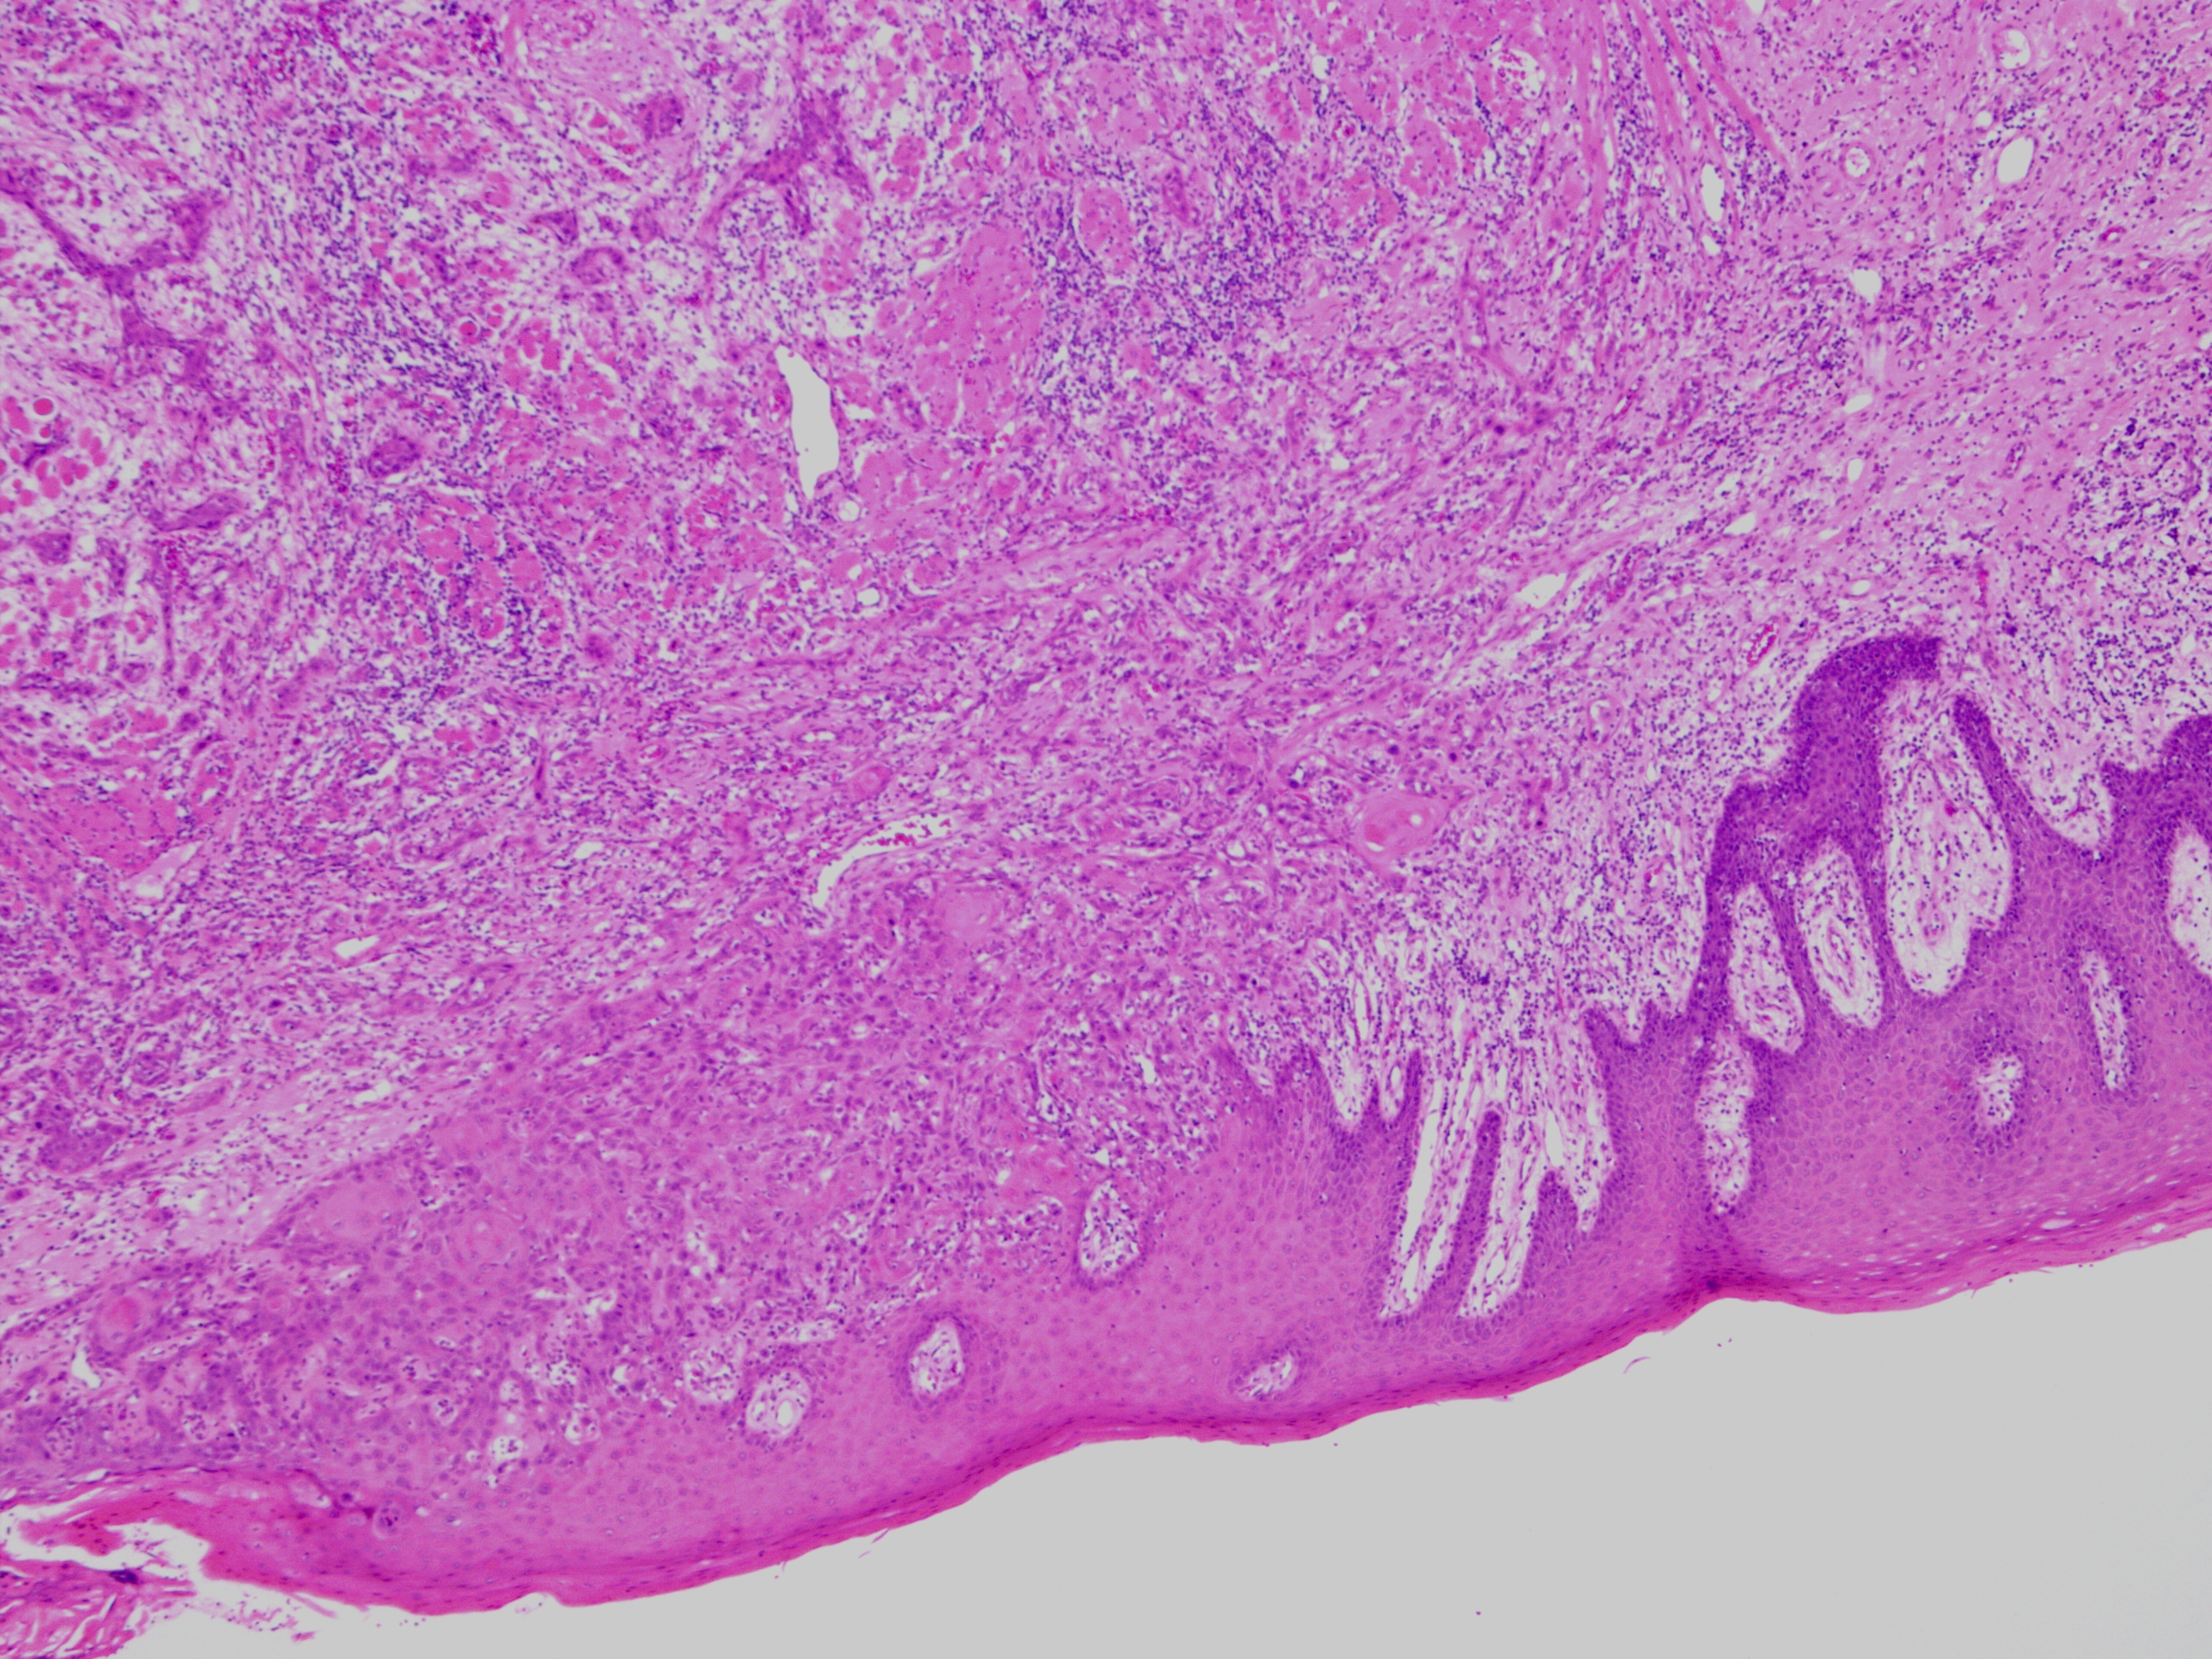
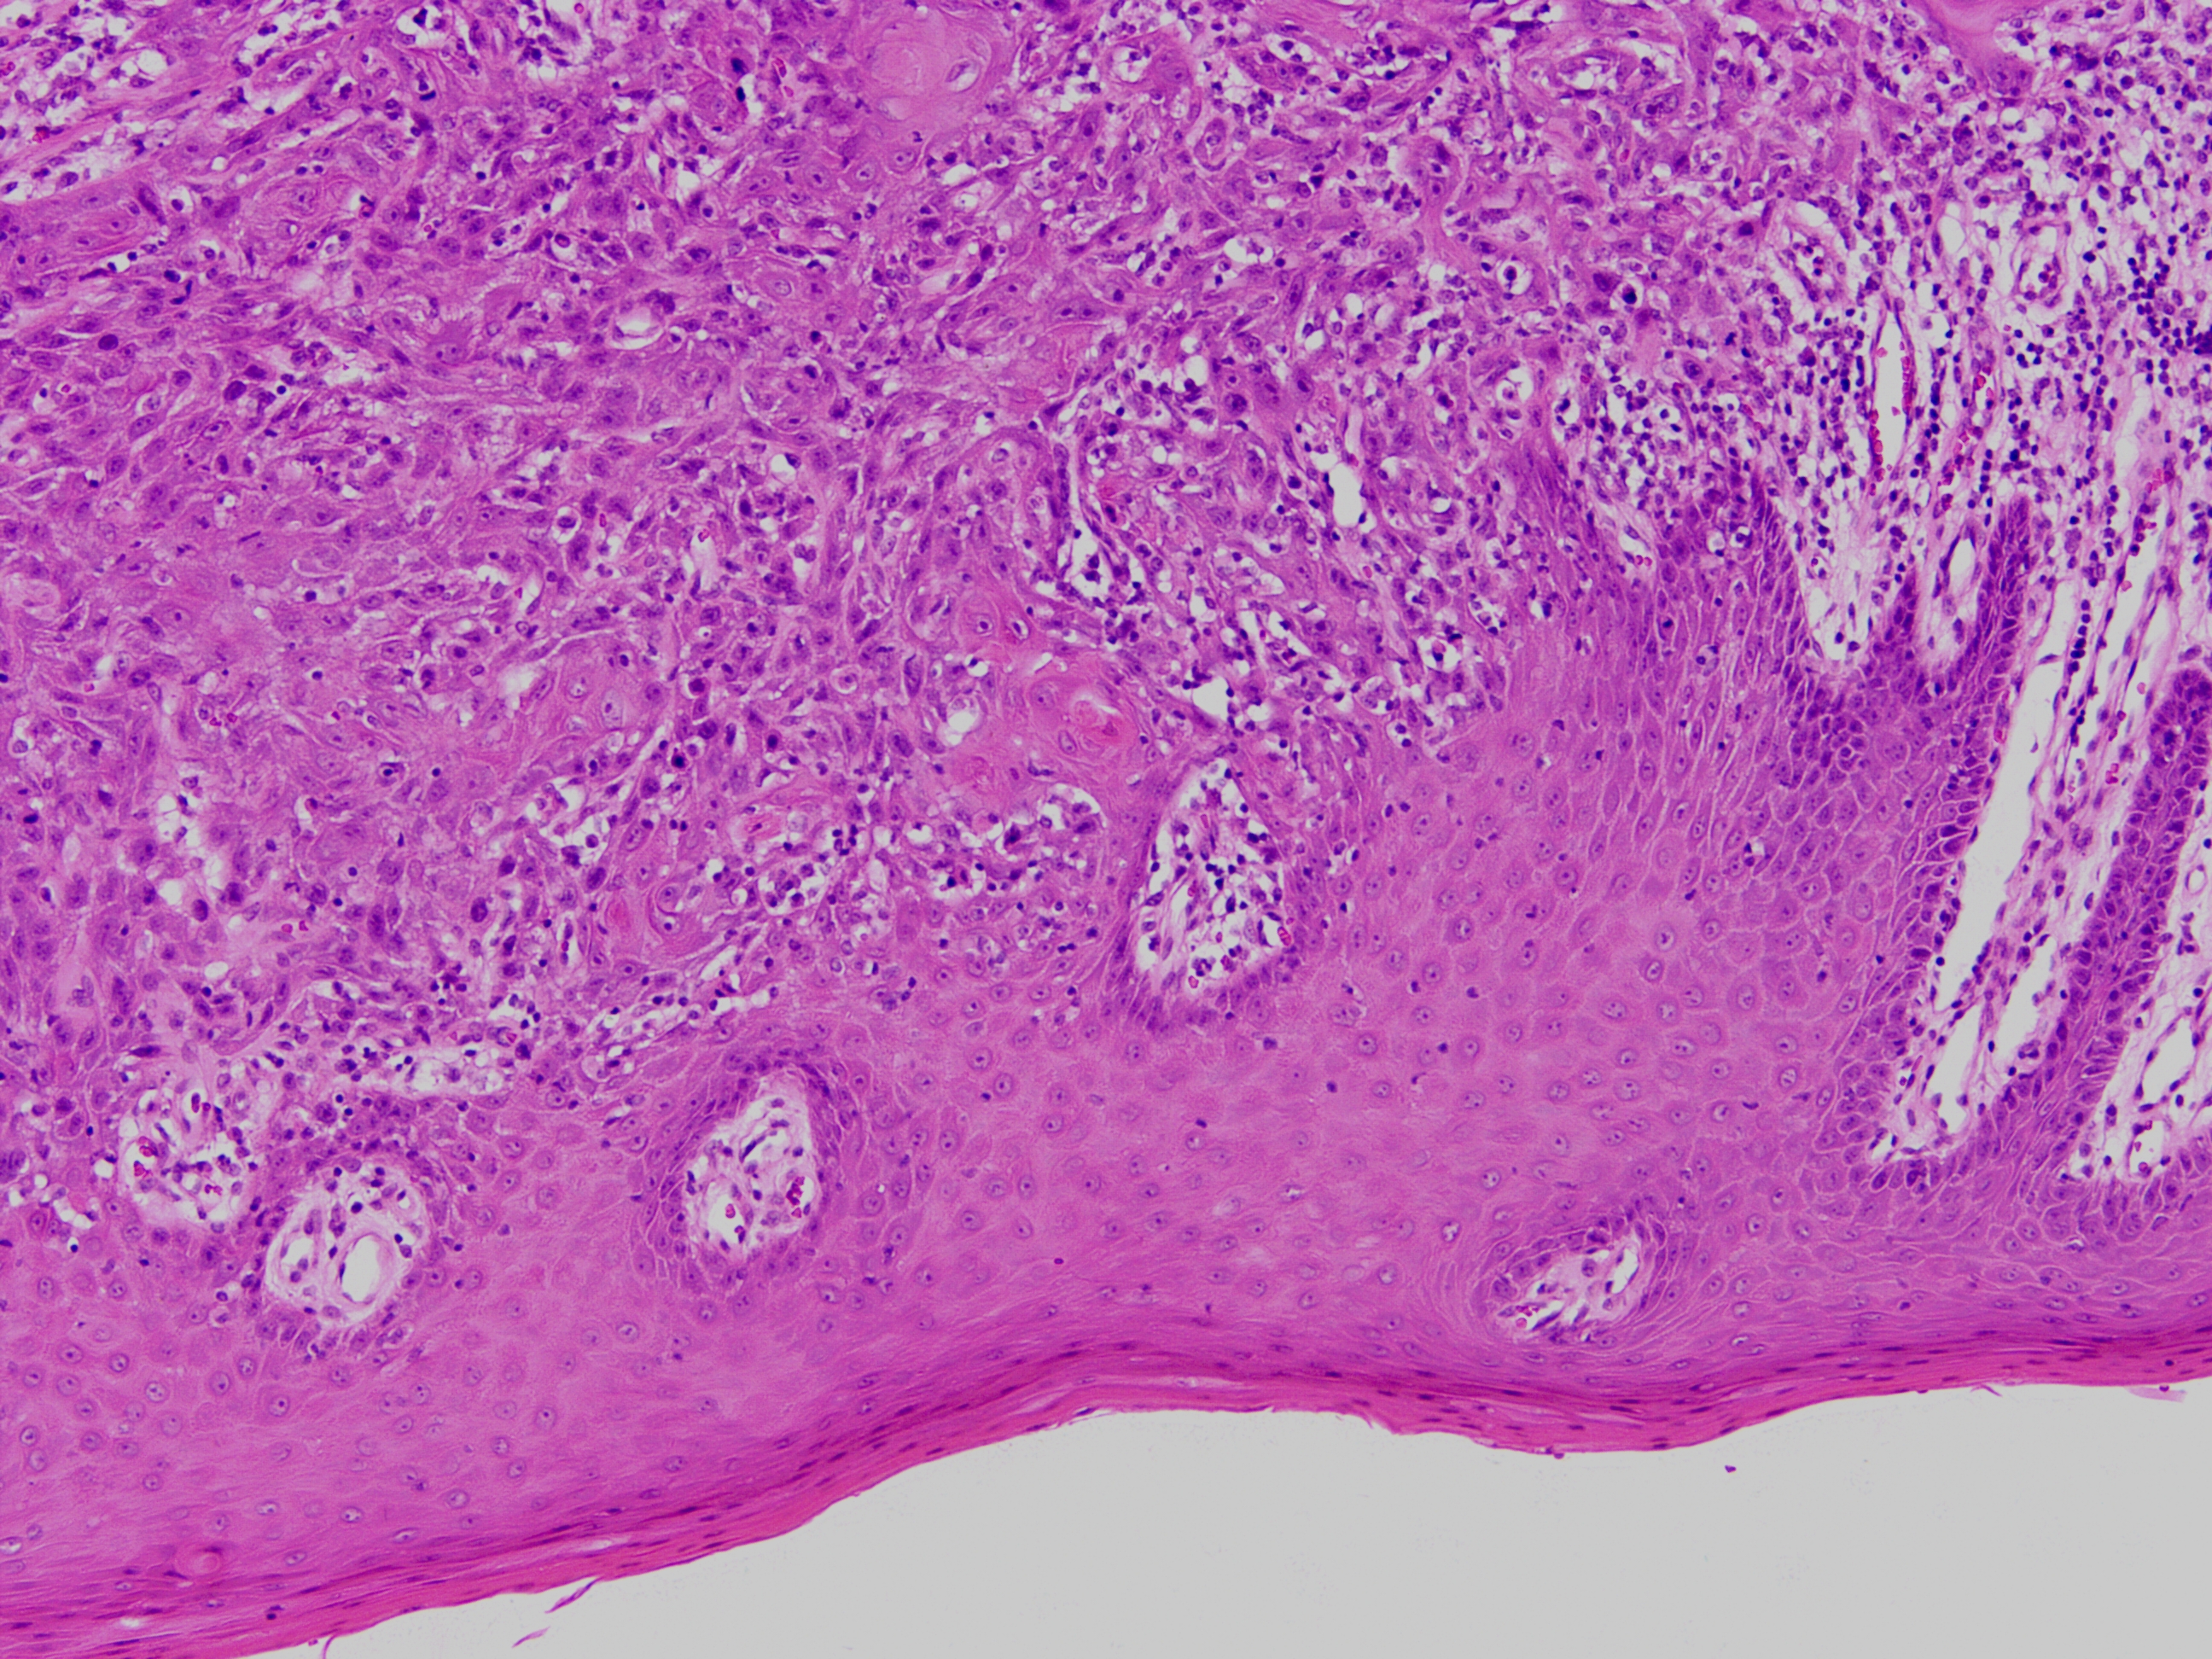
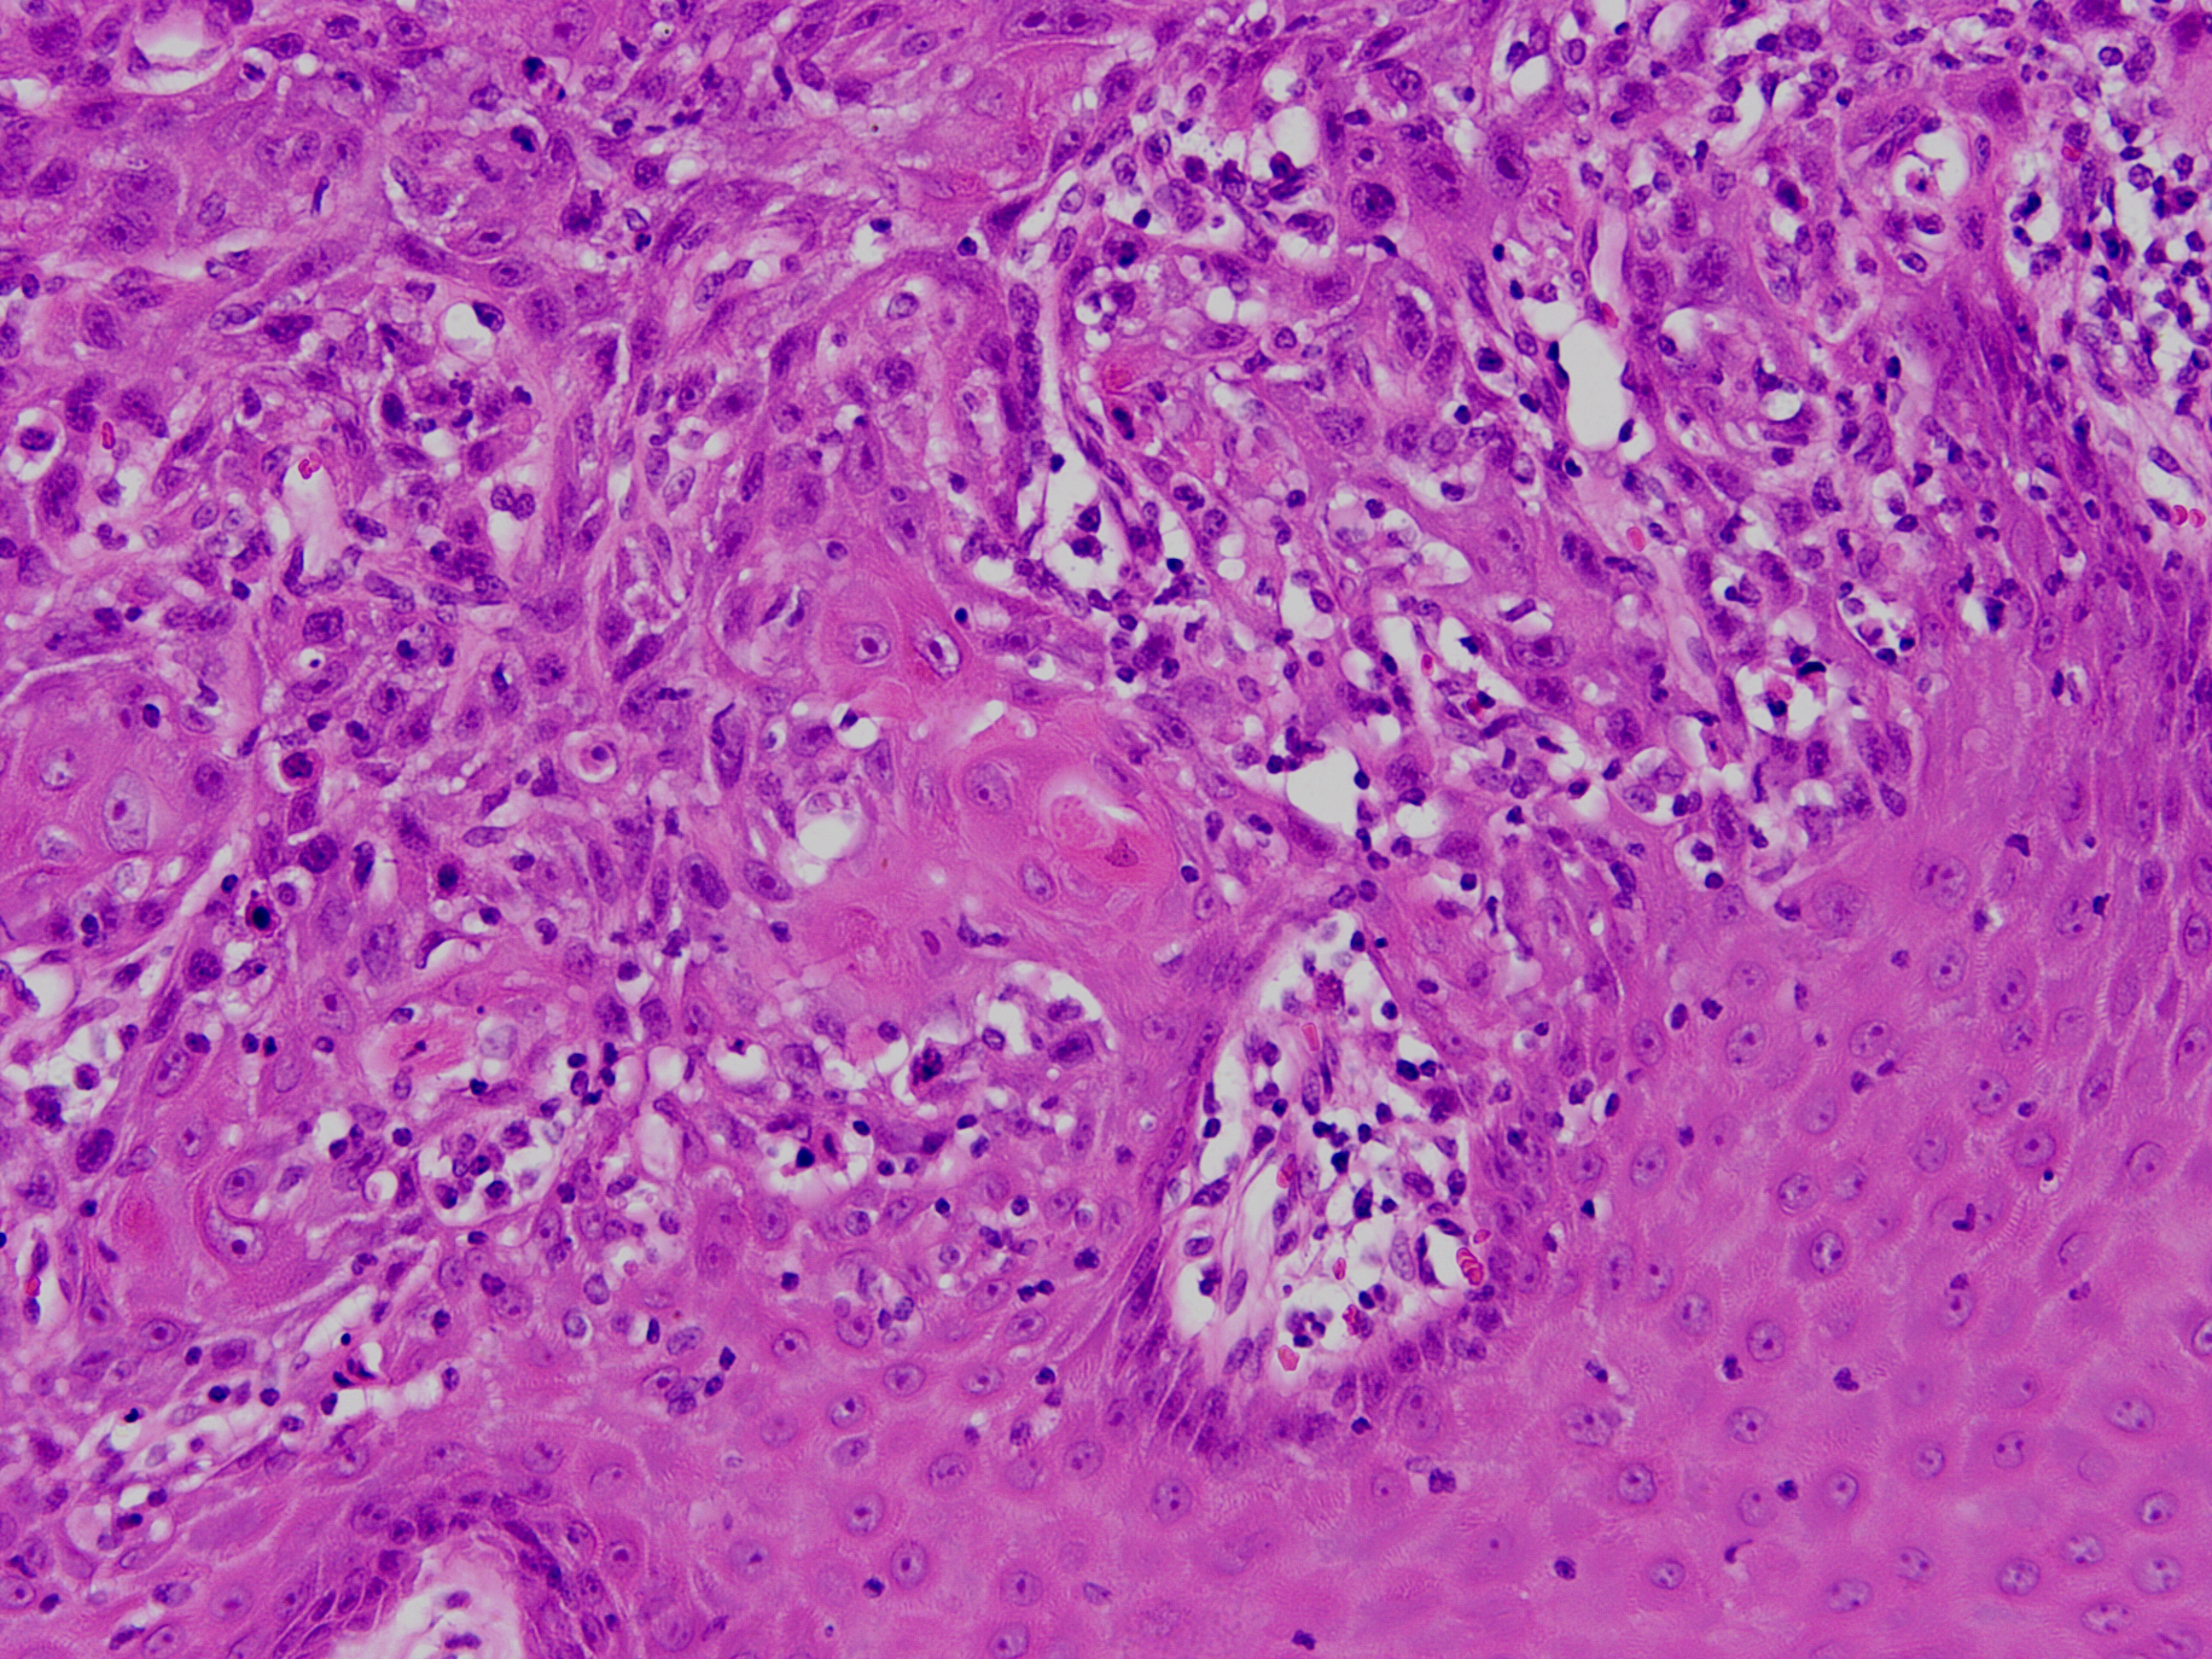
H&E-stained tissue from a patient who had surgery for a lesion of the tongue. The photos show the lesion at total magnifications of 40×, 100× and 200×, in that order.
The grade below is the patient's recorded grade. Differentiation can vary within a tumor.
The recorded diagnosis is squamous cell carcinoma (SCC), poorly differentiated.